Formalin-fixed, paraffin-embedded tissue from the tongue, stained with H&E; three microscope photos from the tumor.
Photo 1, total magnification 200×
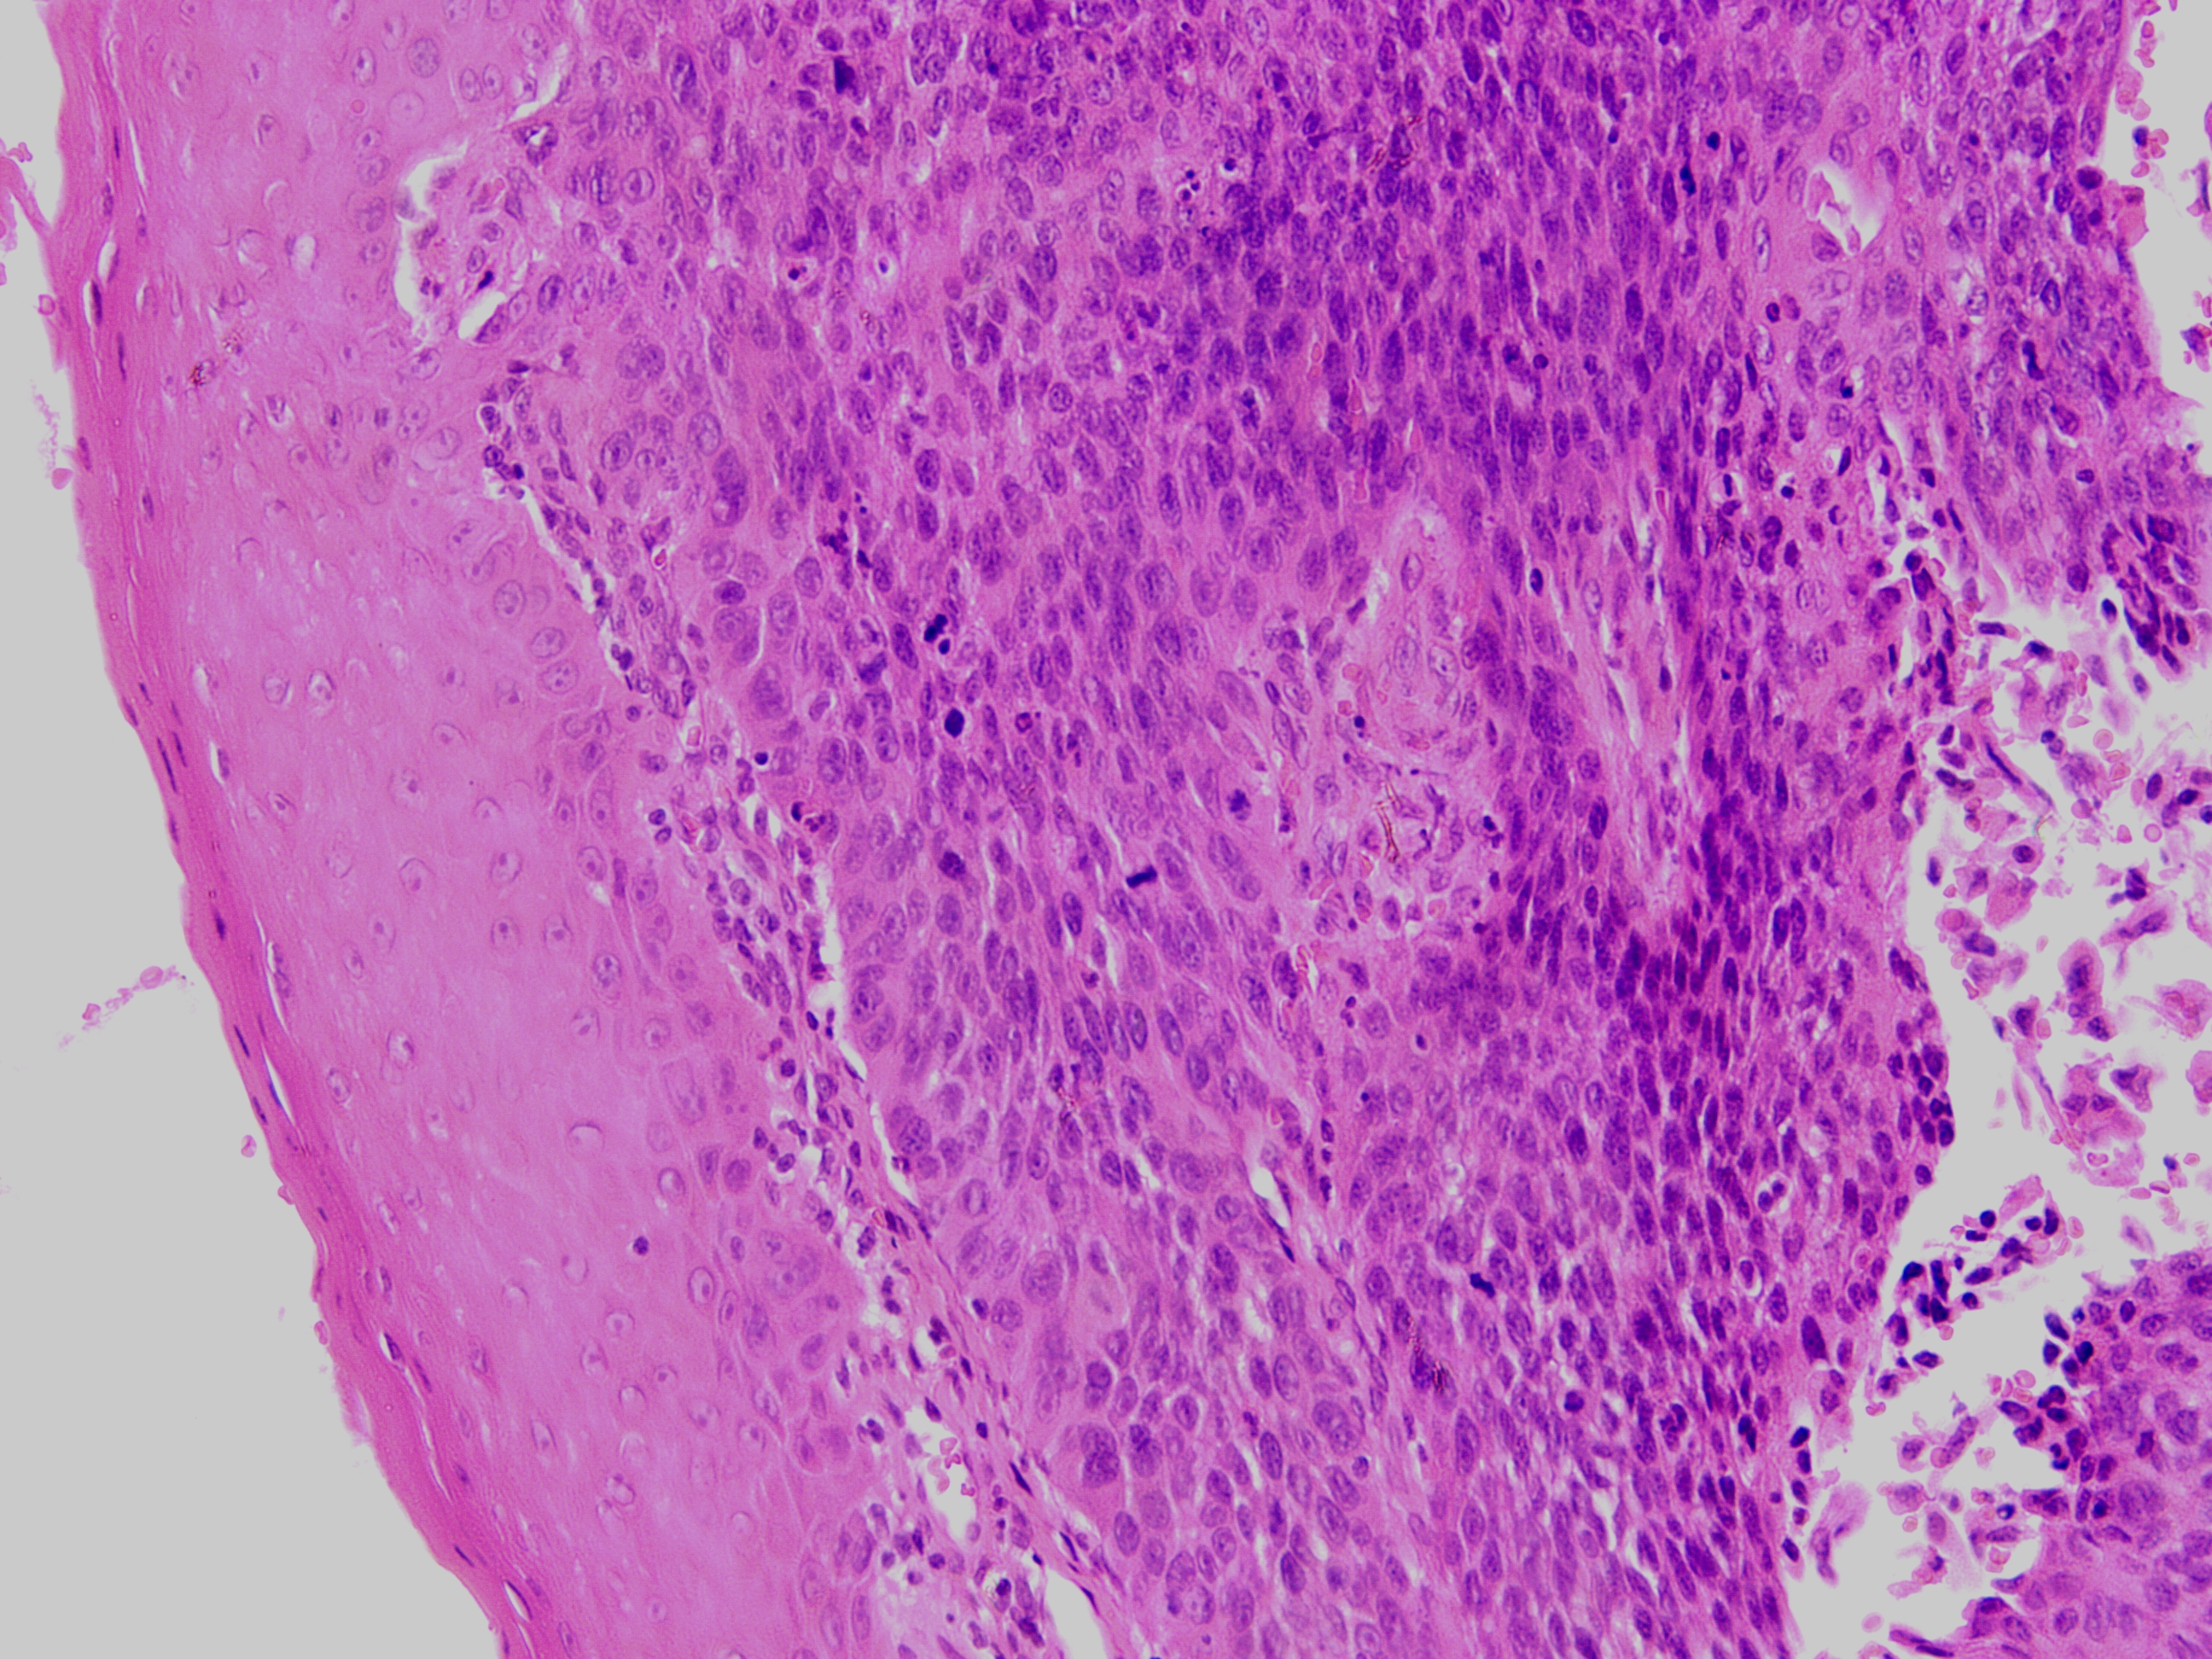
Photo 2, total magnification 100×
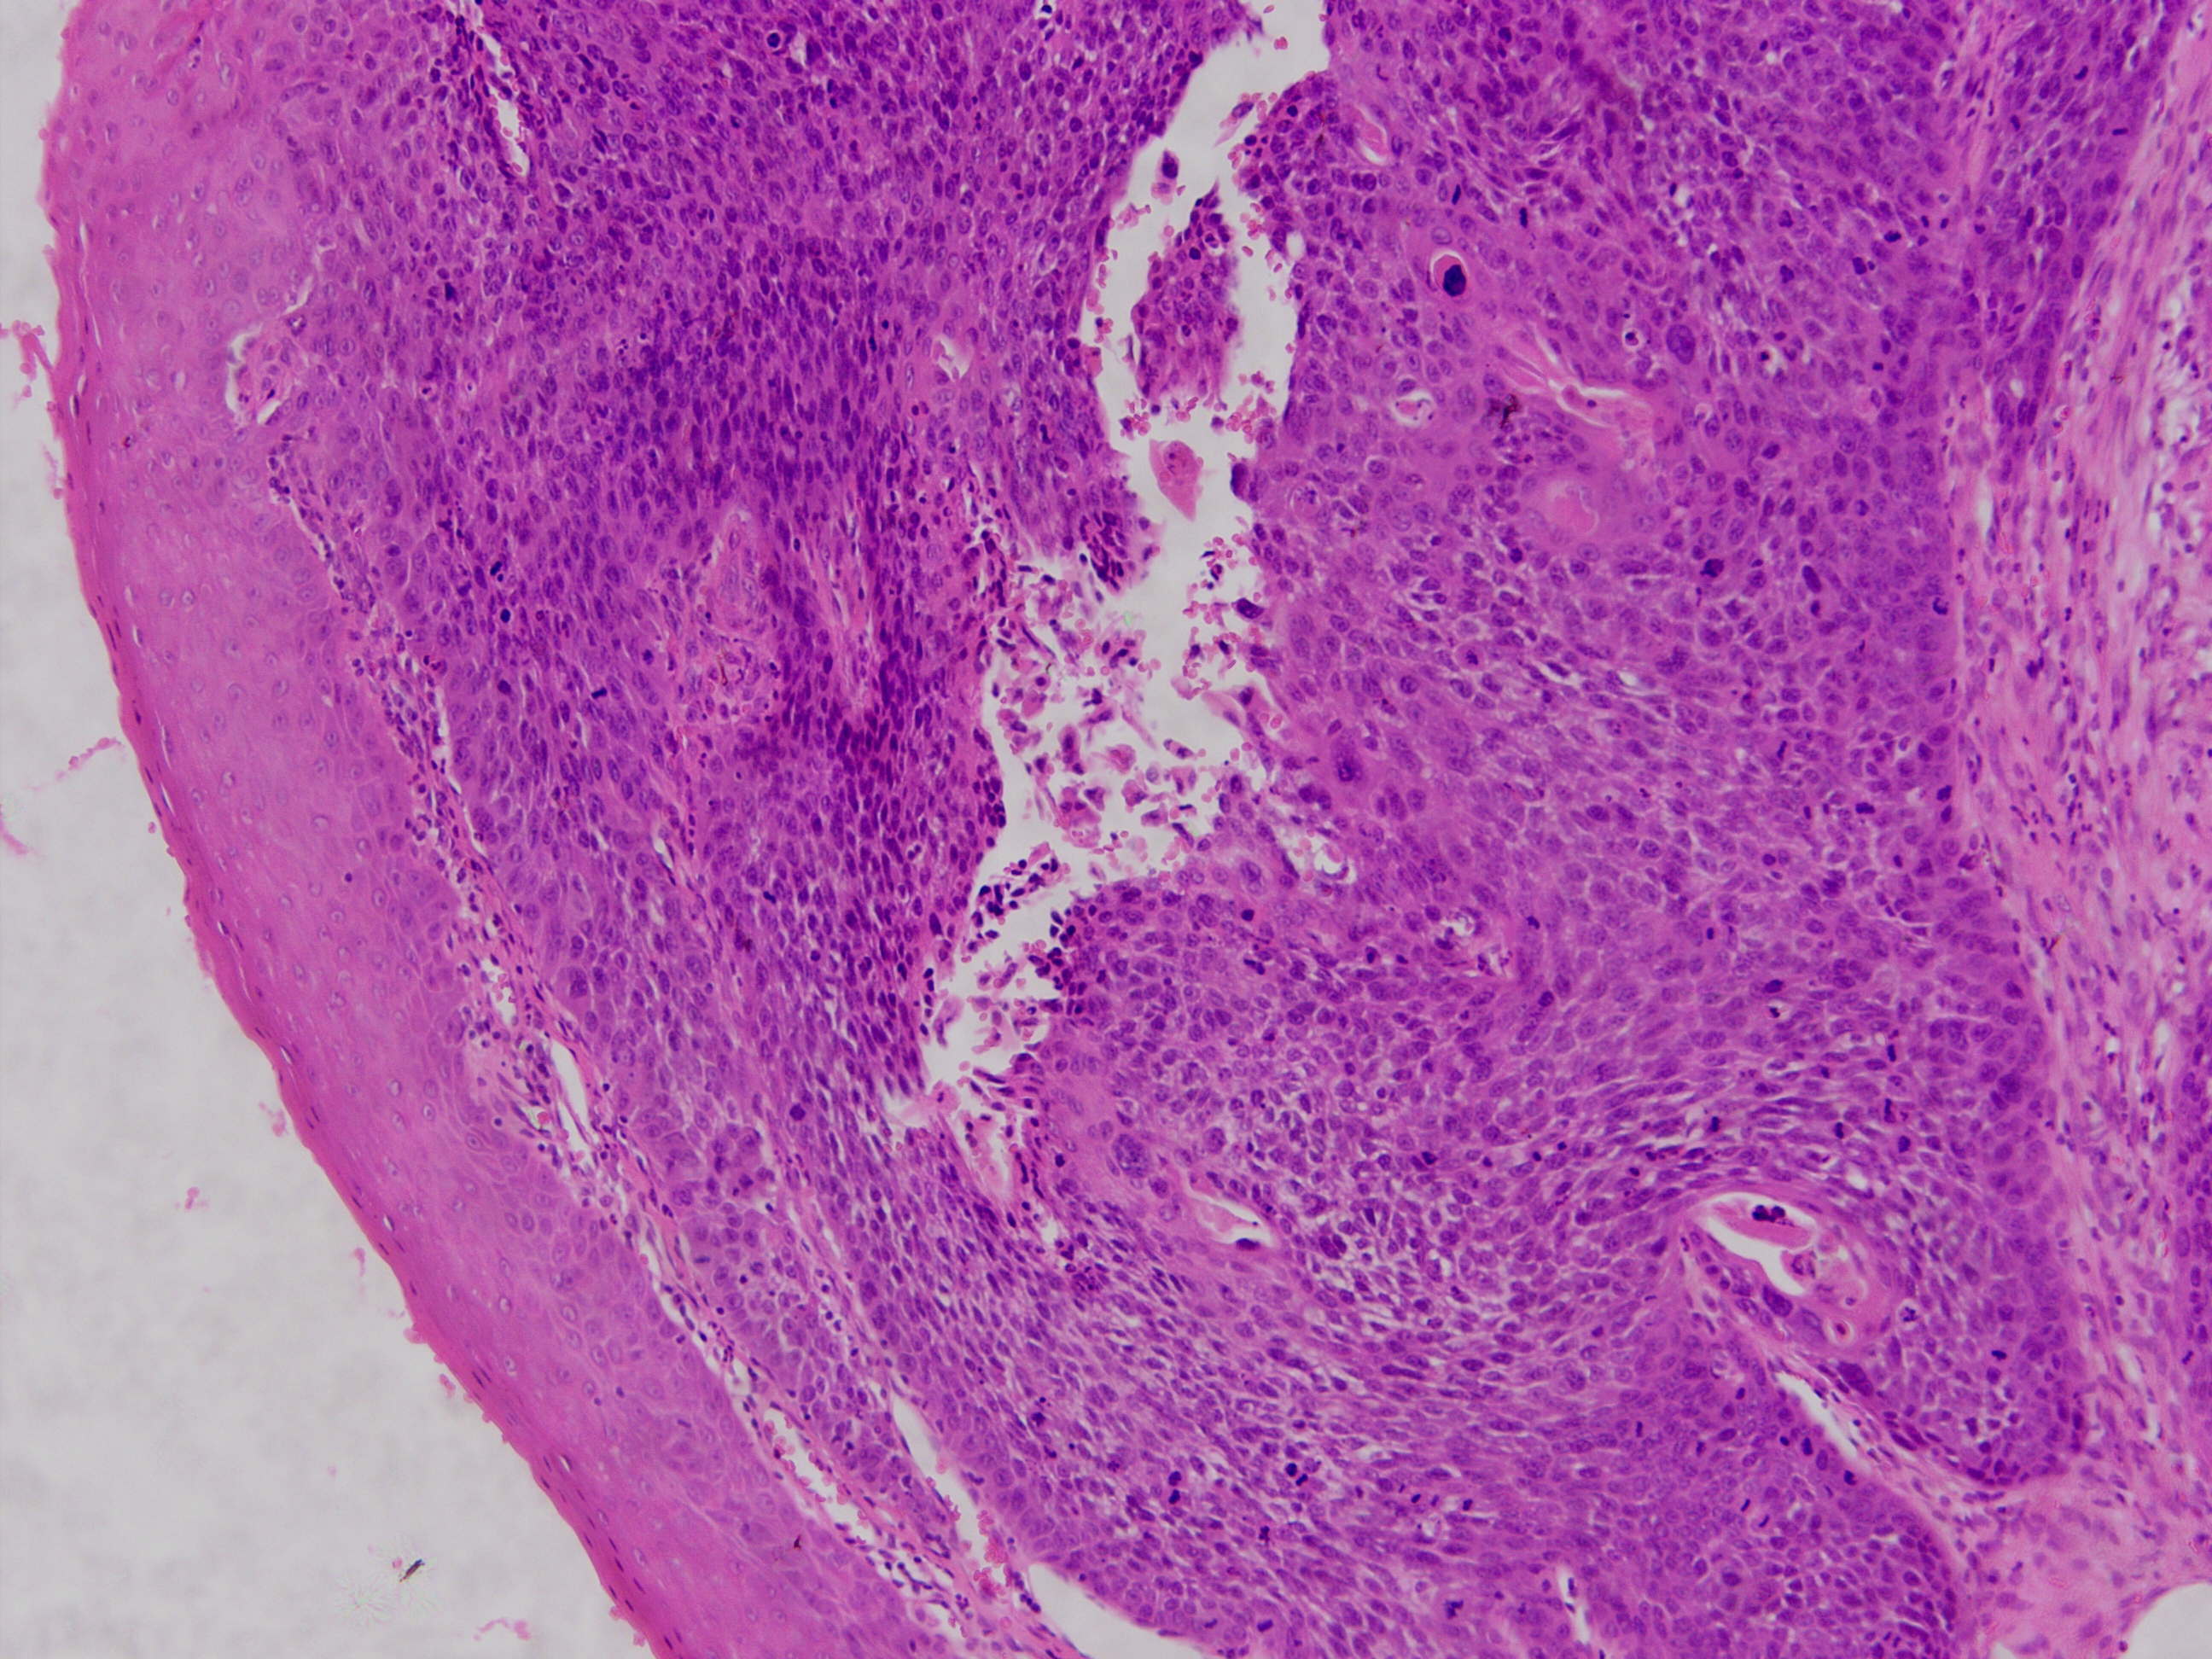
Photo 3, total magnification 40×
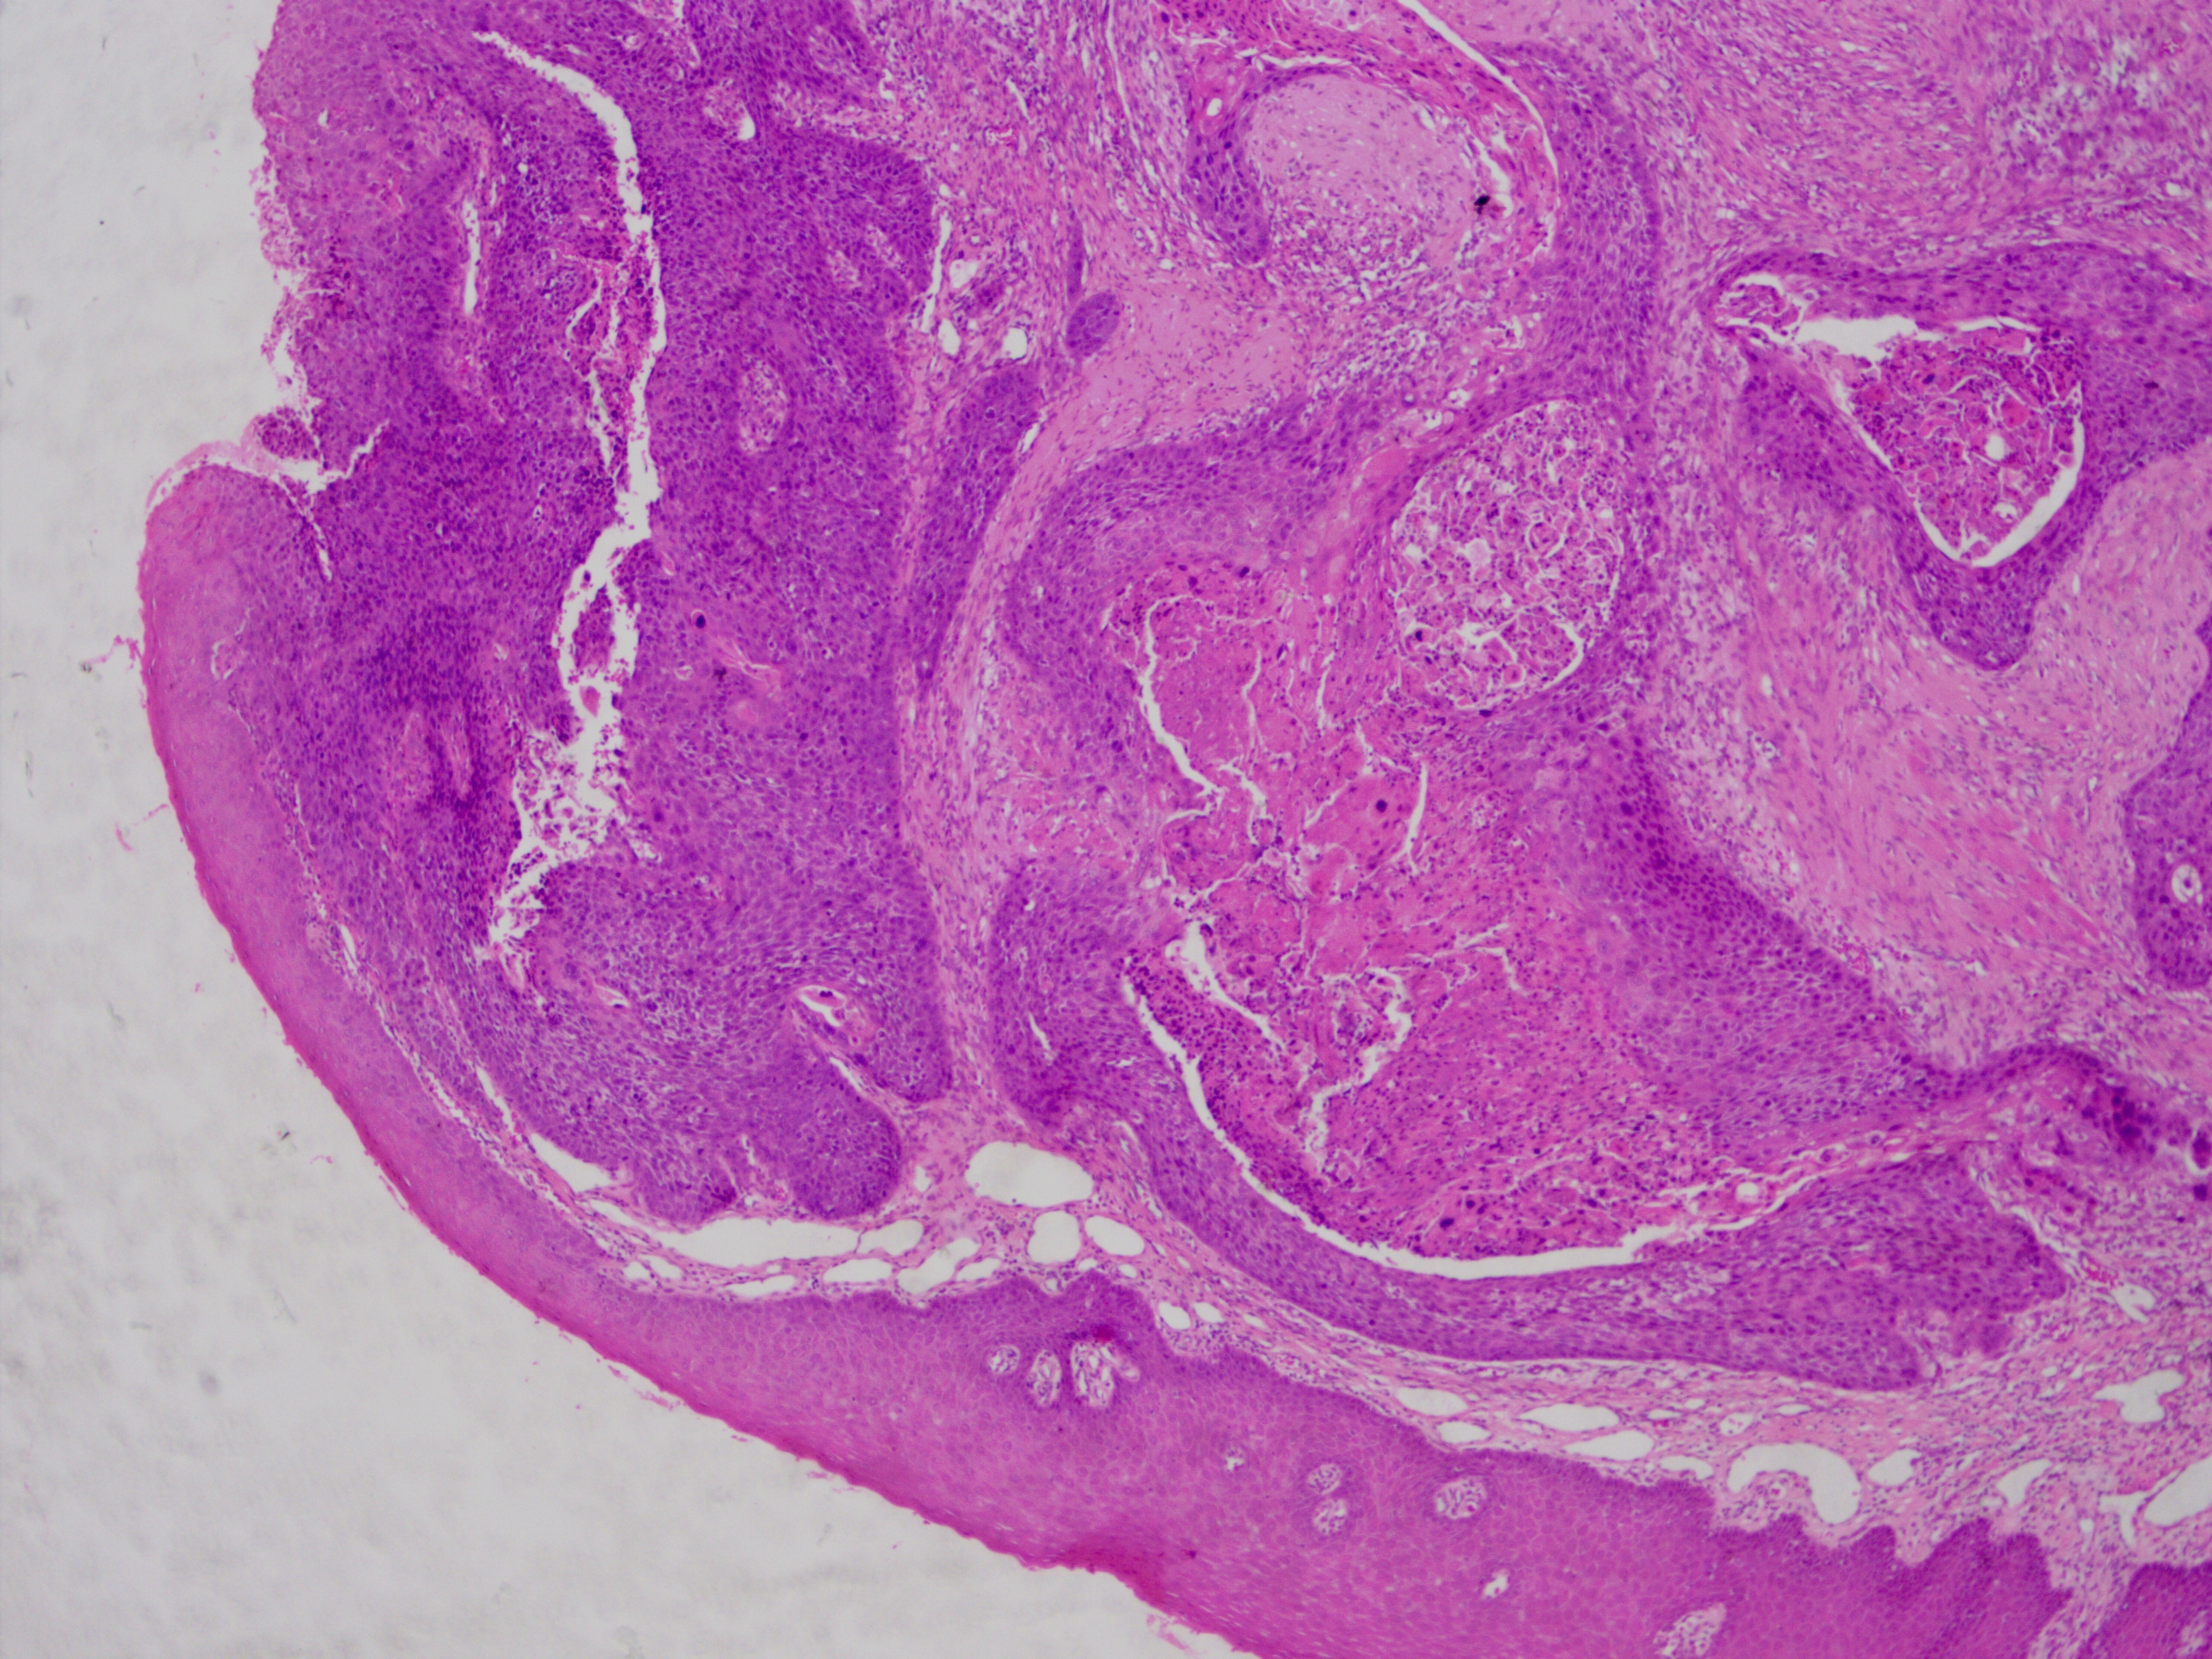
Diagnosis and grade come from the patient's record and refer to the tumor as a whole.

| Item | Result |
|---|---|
| Diagnosis | squamous cell carcinoma |
| Histologic grade | moderately differentiated |